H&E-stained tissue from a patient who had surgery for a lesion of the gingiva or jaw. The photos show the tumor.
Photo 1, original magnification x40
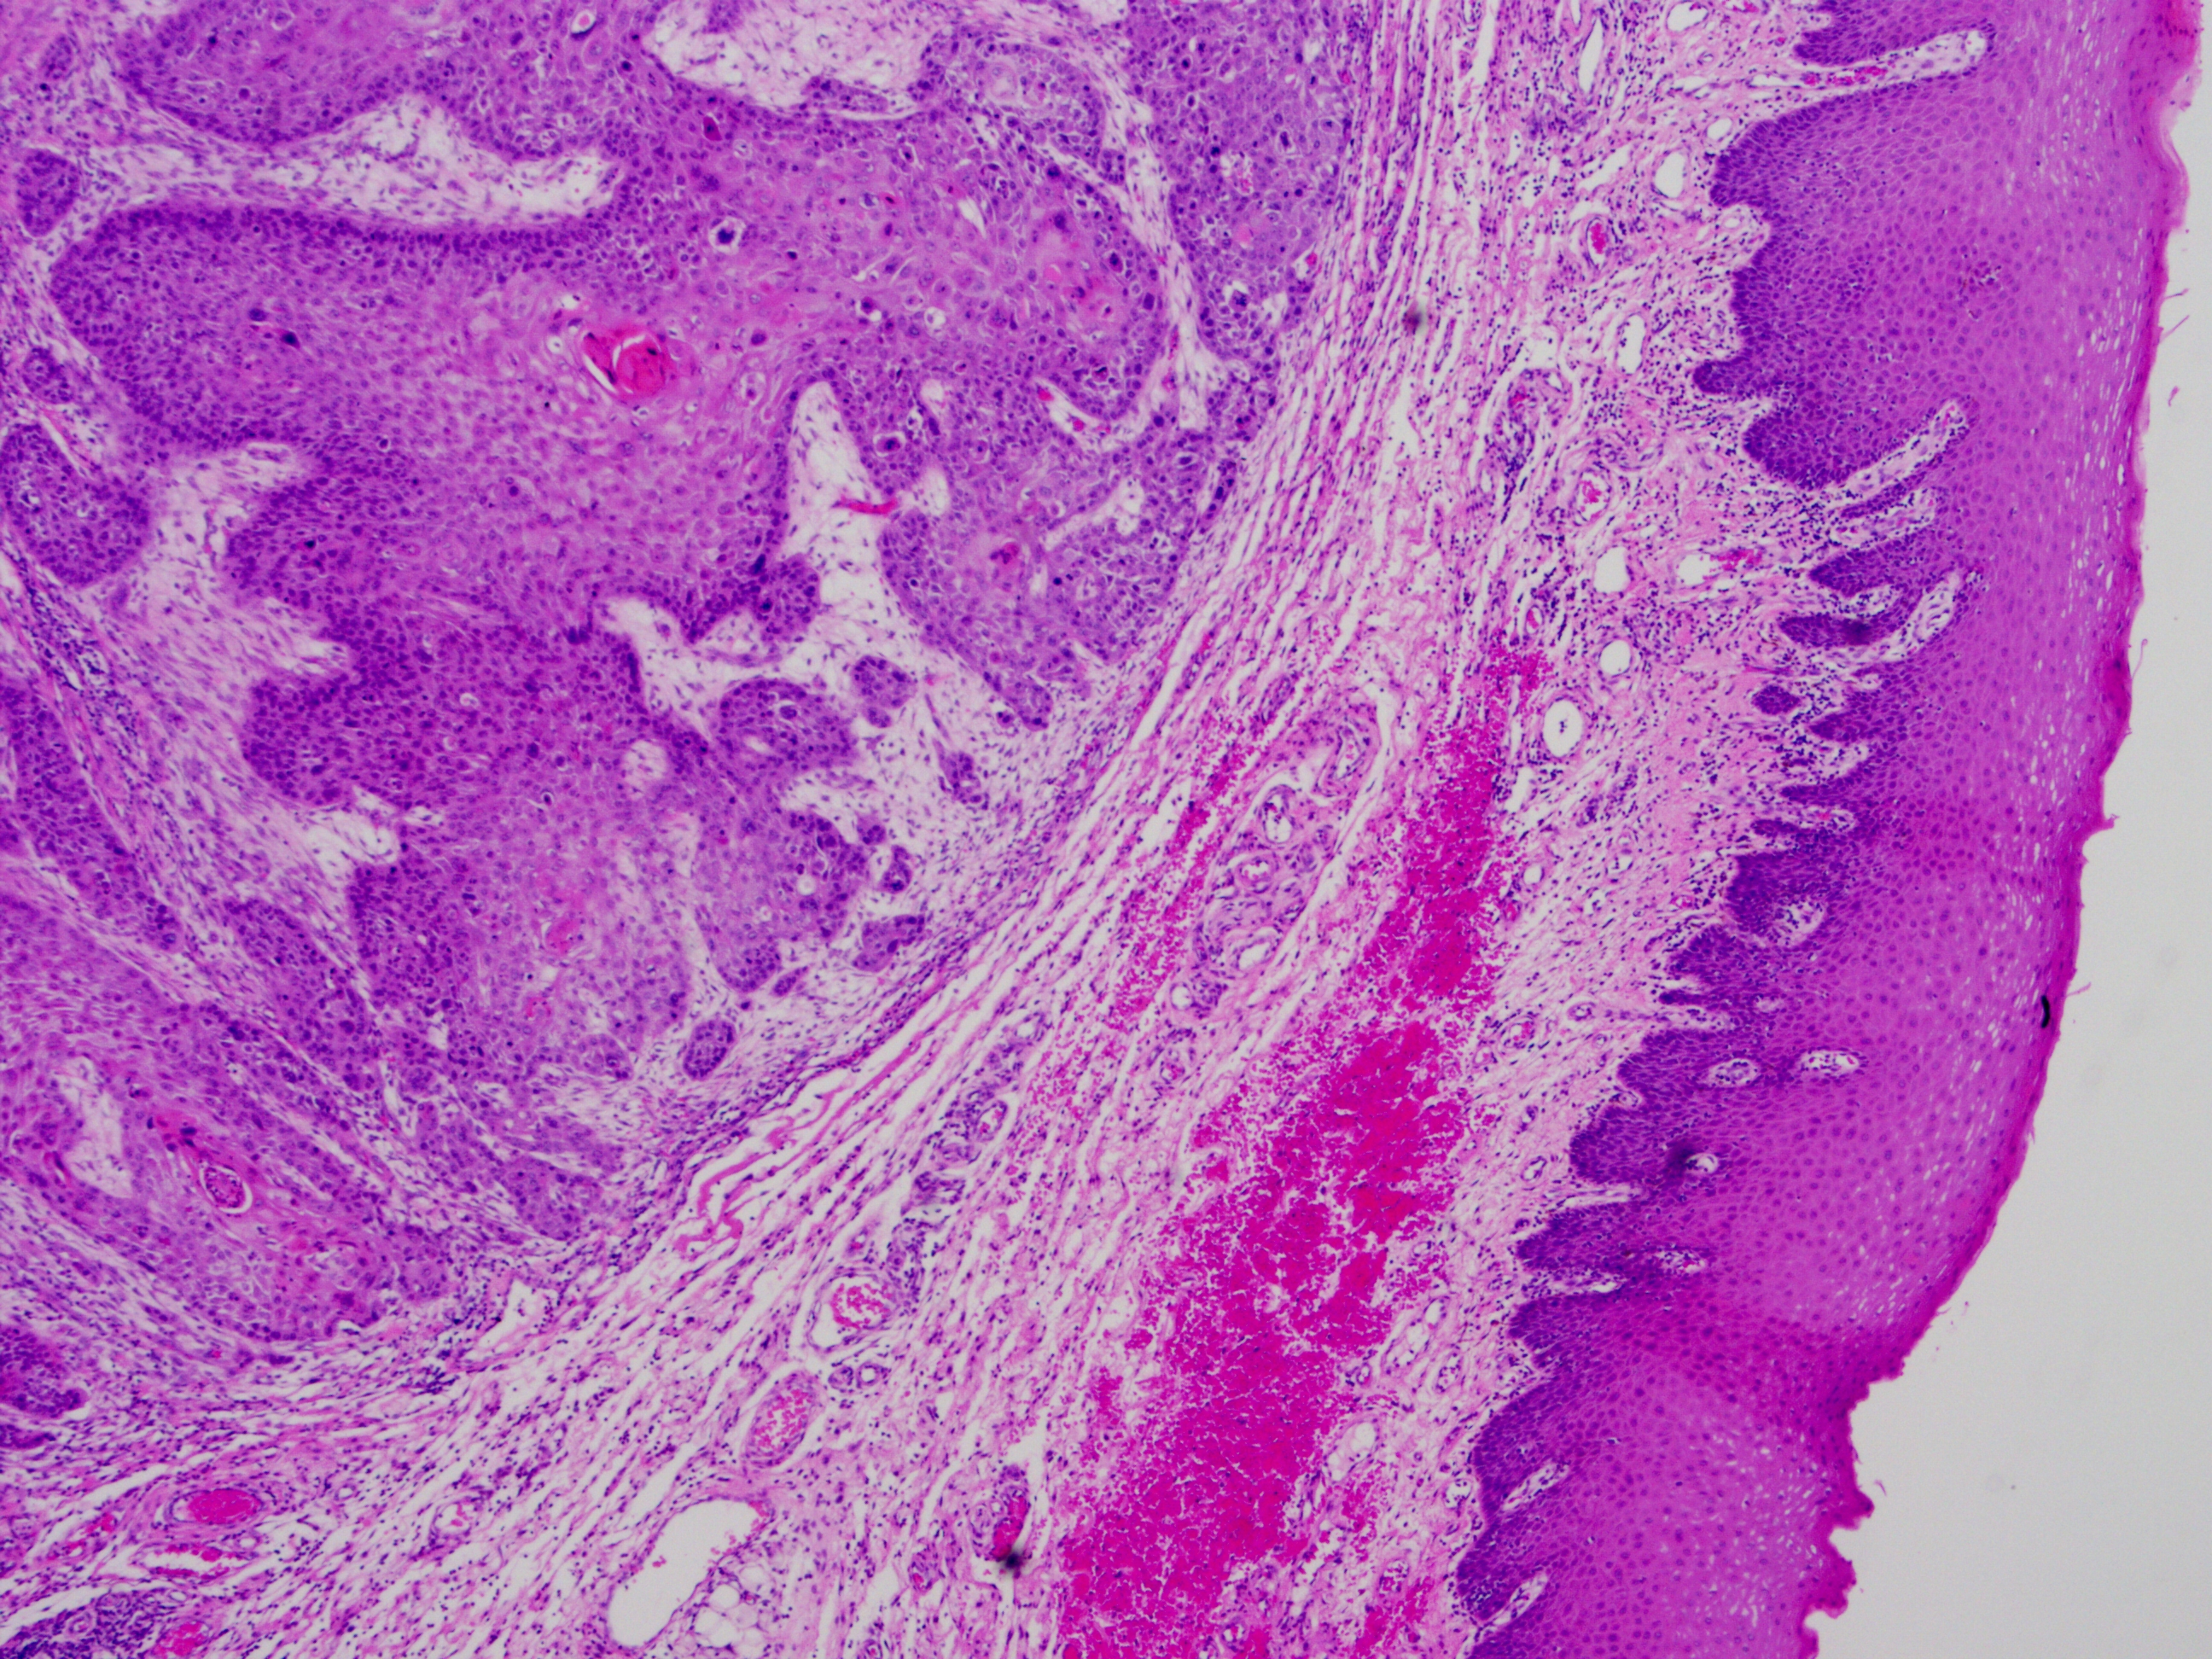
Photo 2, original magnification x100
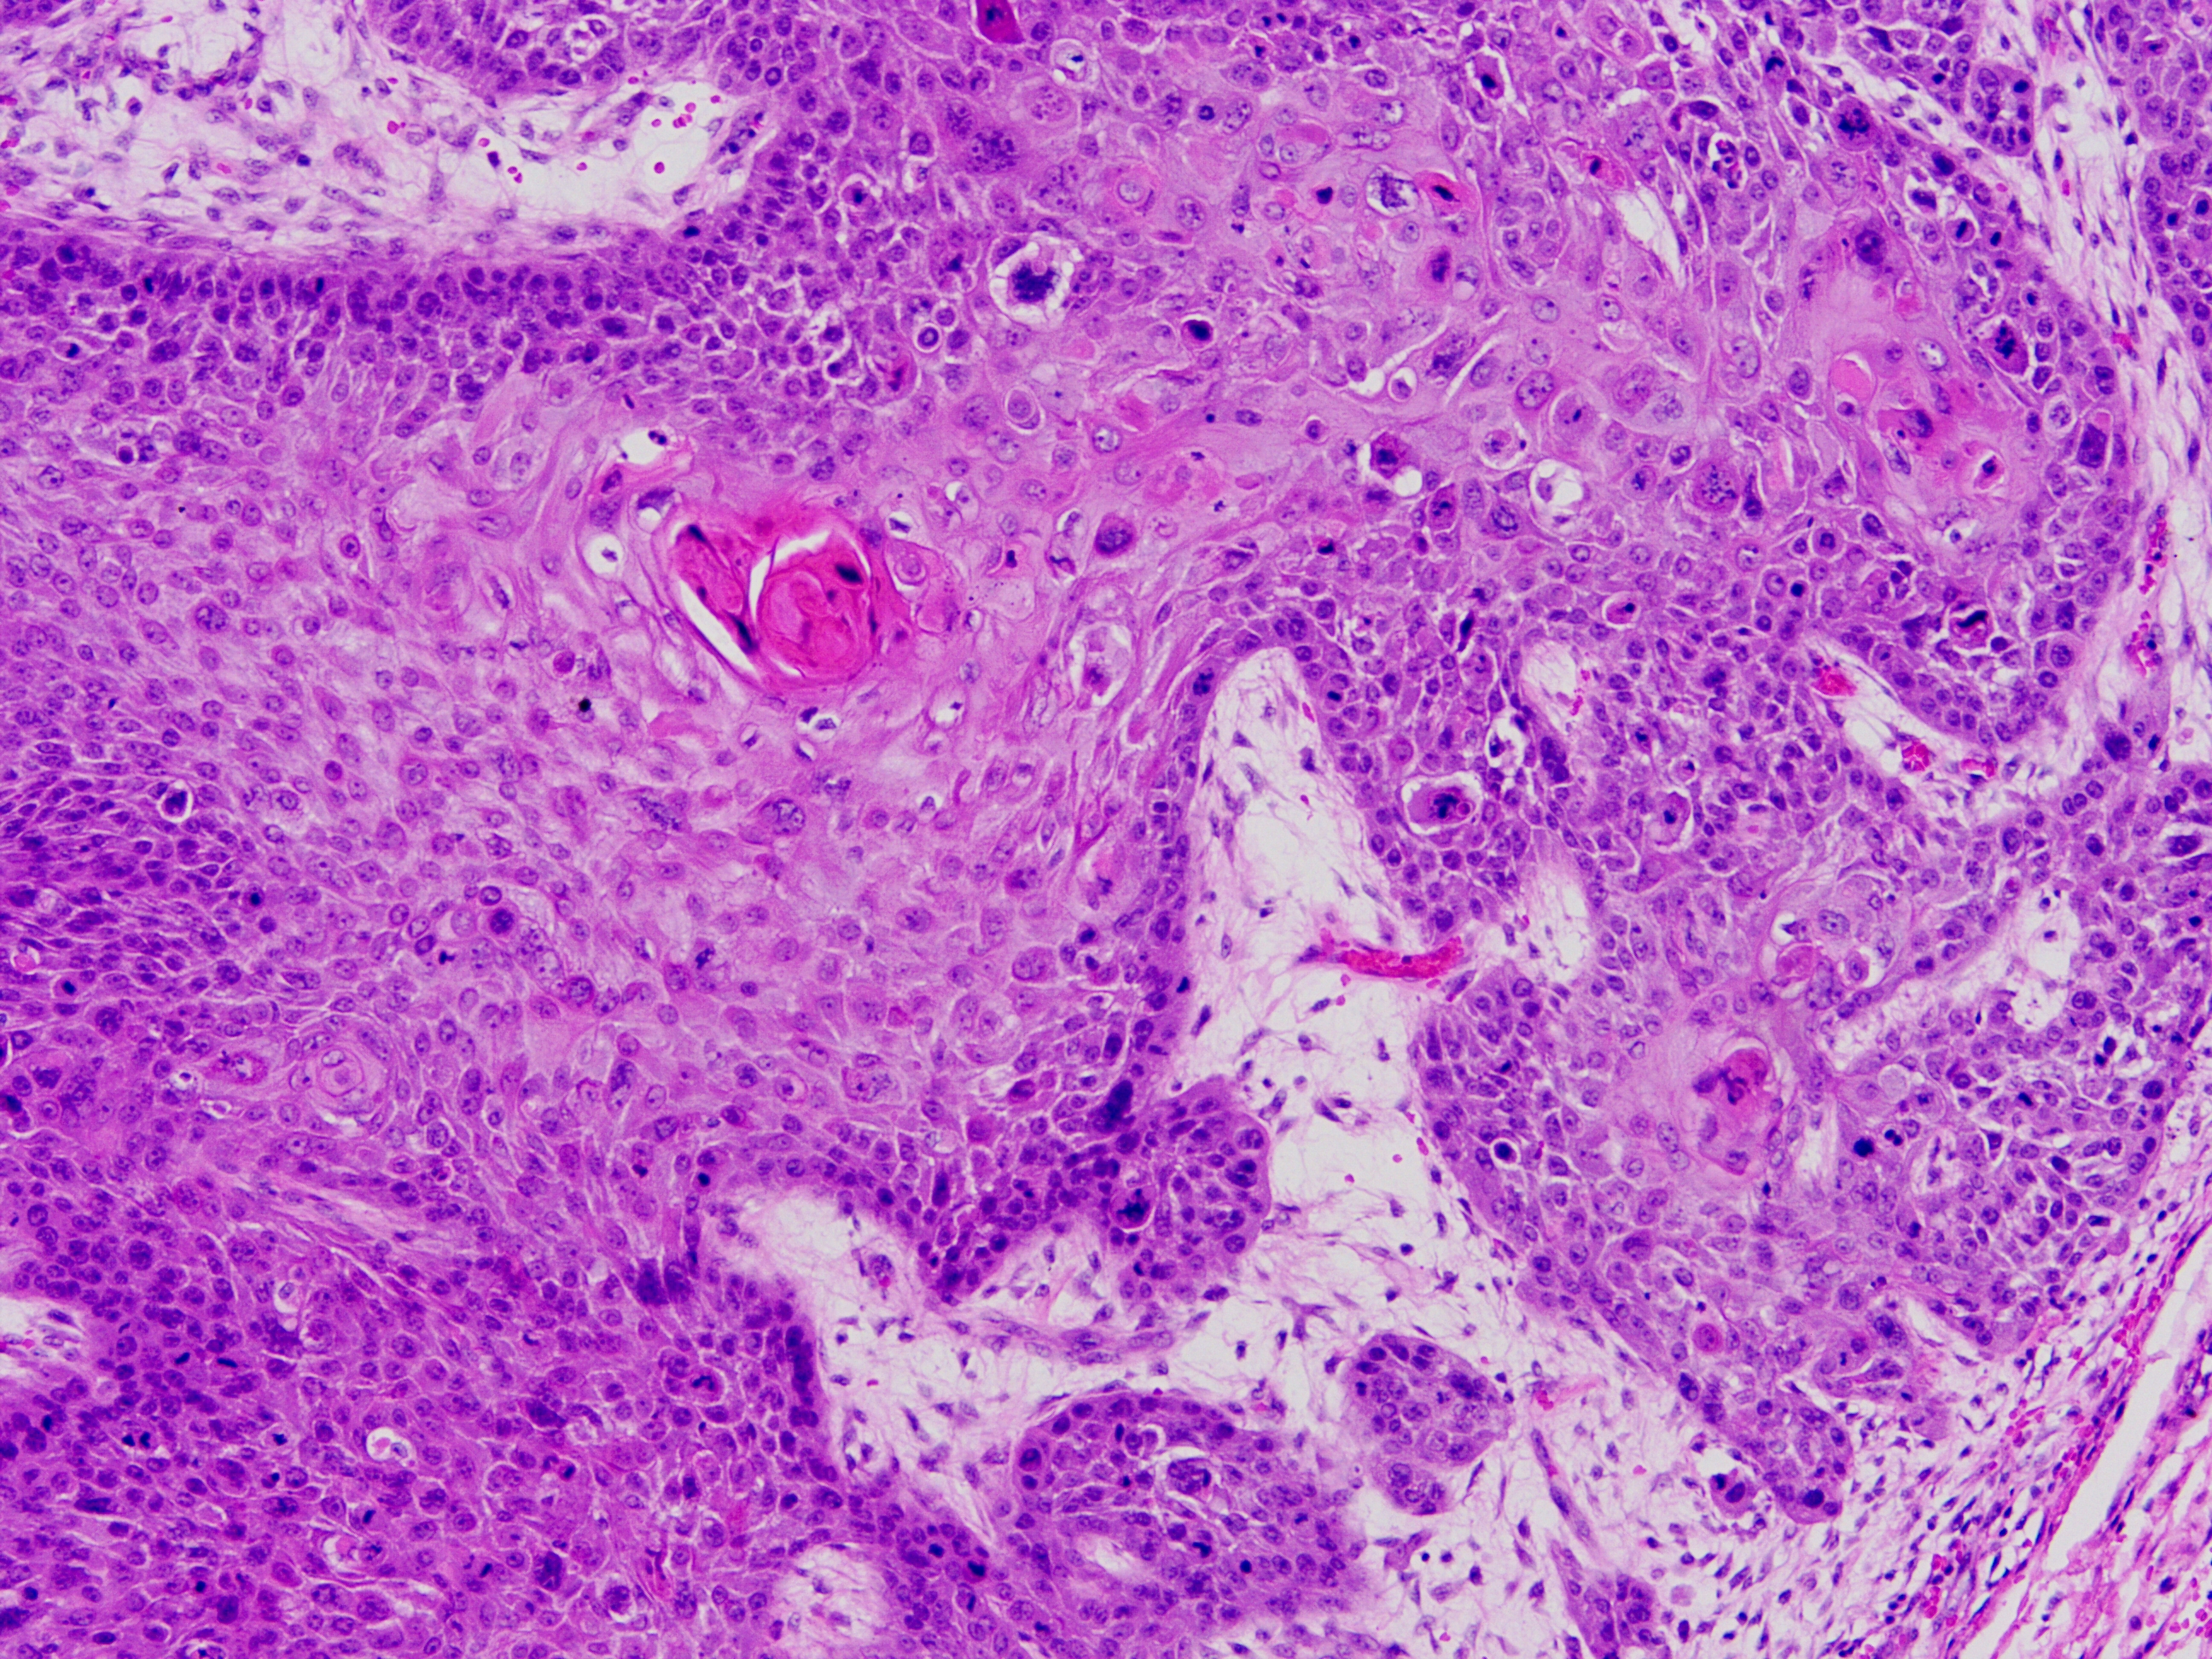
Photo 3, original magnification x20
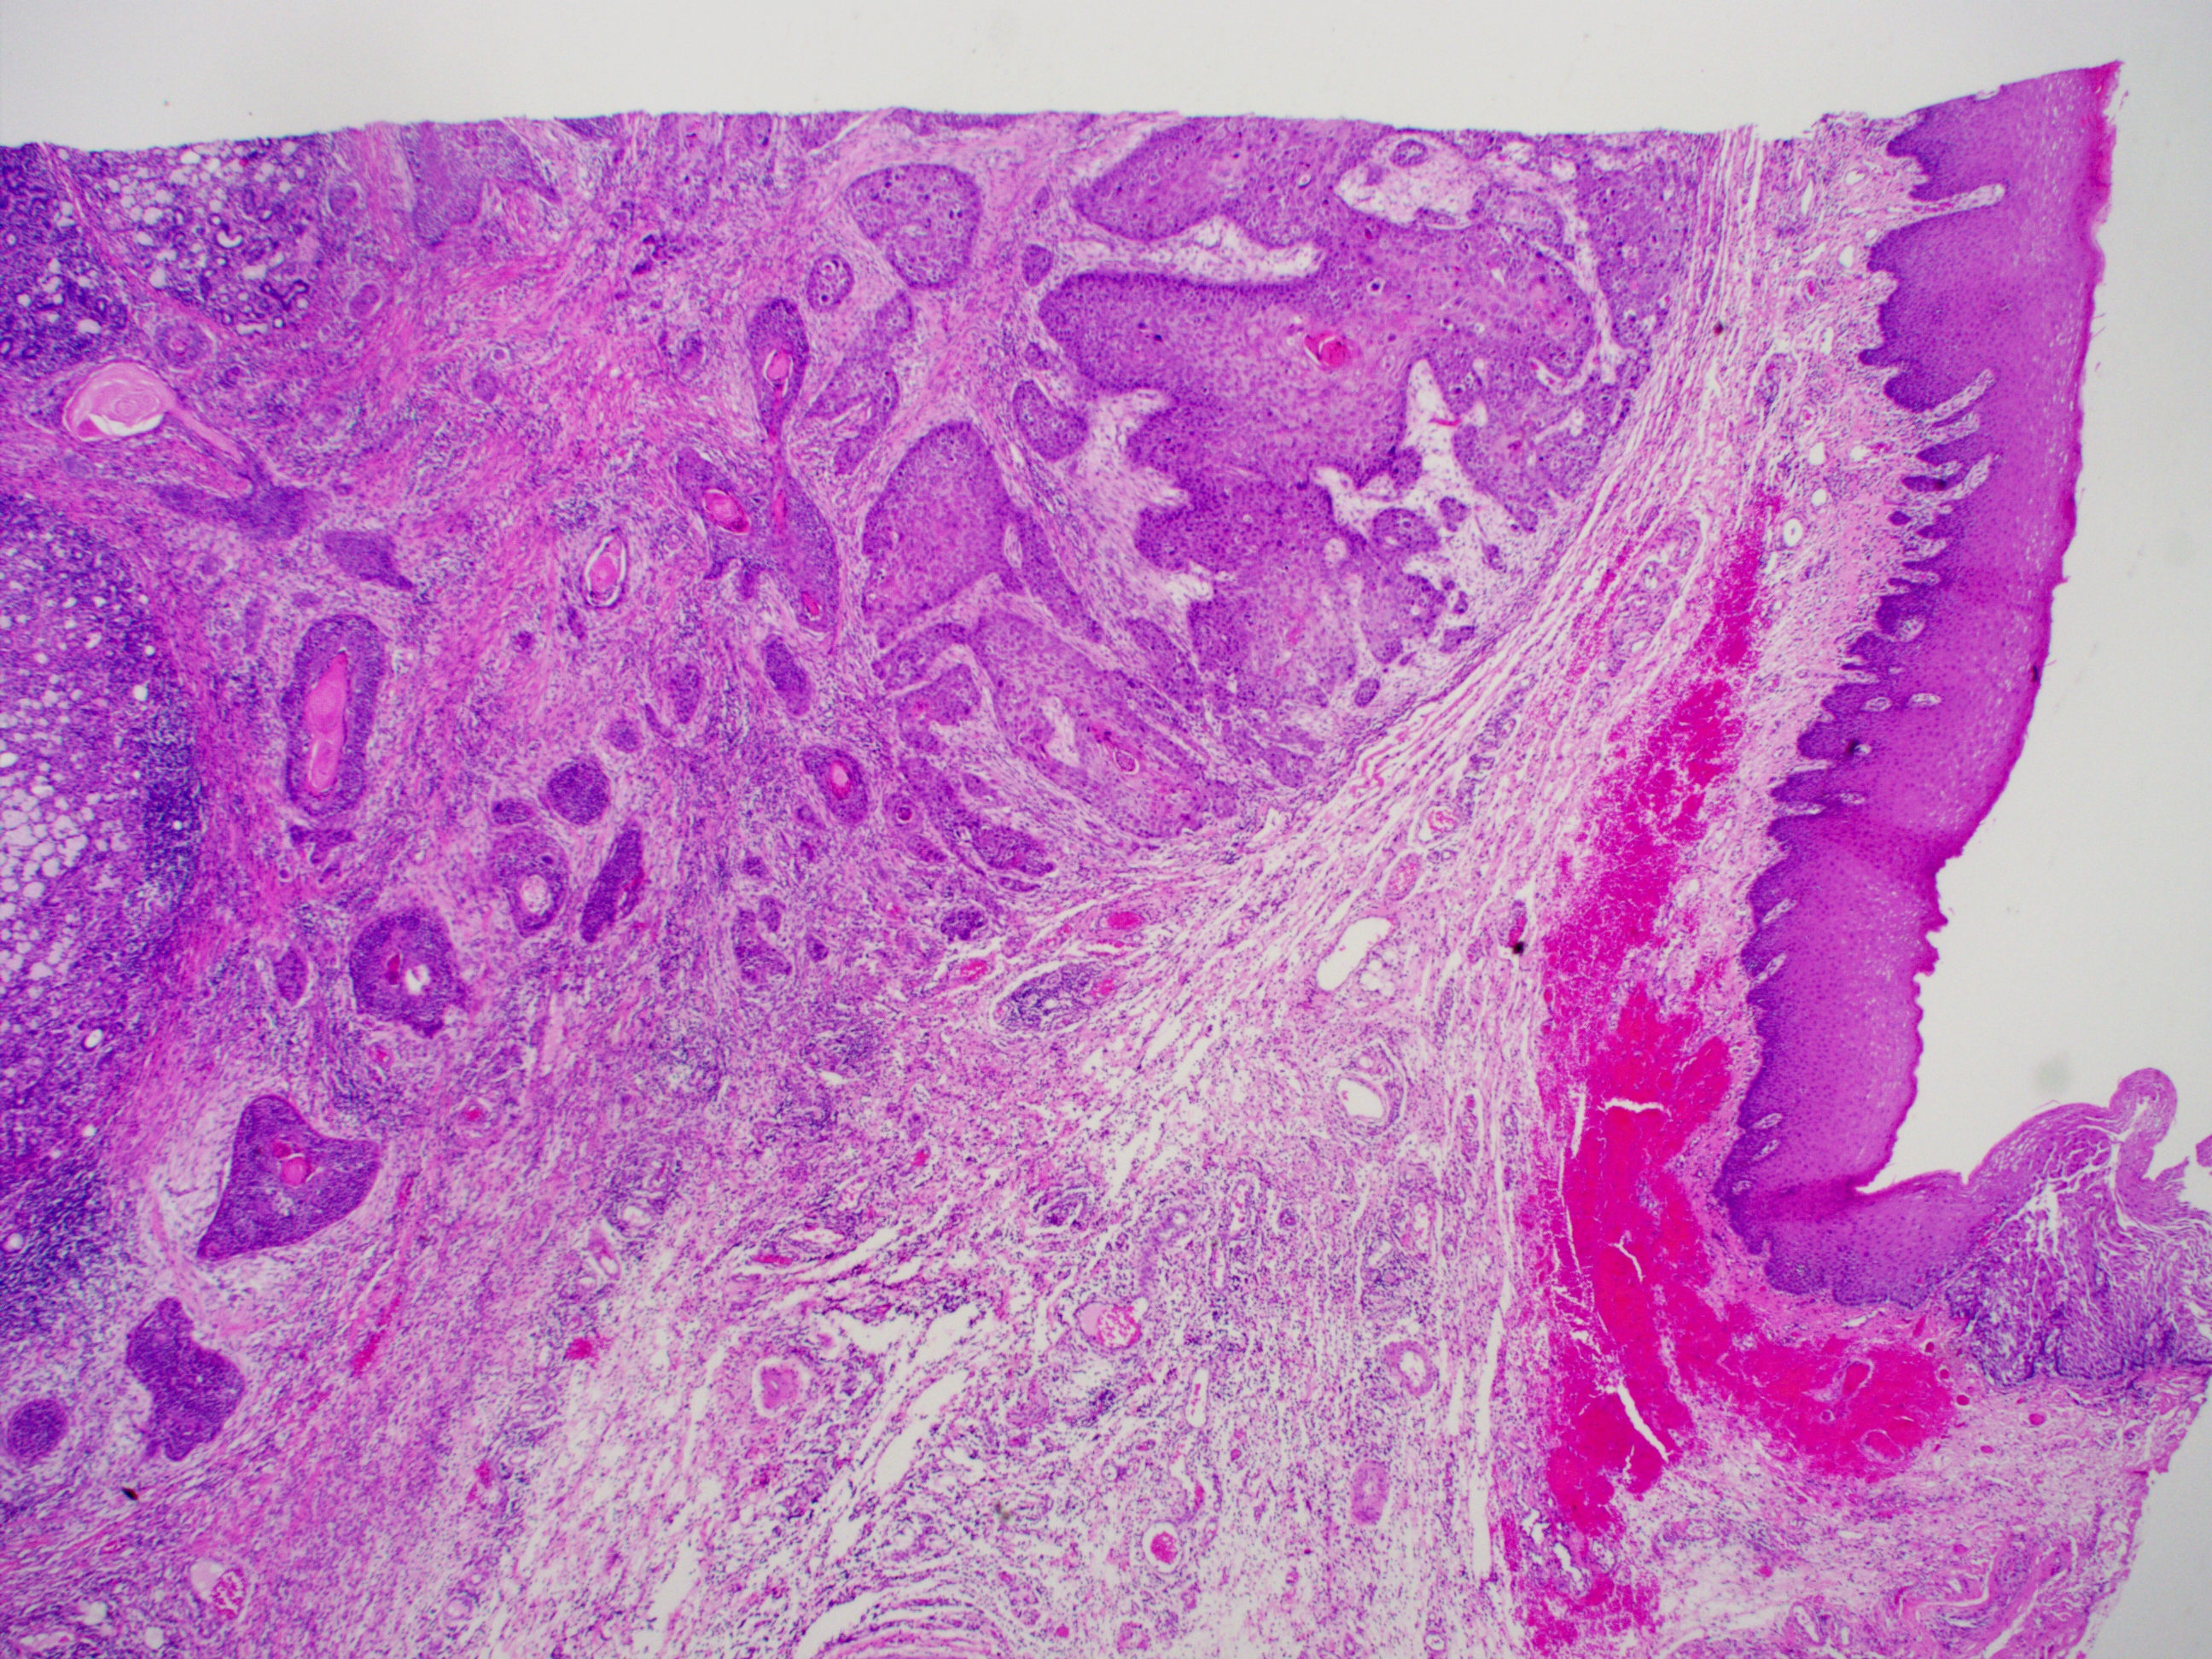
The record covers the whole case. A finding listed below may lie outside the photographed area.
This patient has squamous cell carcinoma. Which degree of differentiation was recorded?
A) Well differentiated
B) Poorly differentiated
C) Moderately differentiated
Moderately differentiated (option C).
The patient's record lists intravascular tumor emboli and lymph node metastasis. The record does not list perineural invasion. The record gives the resection margin as negative.